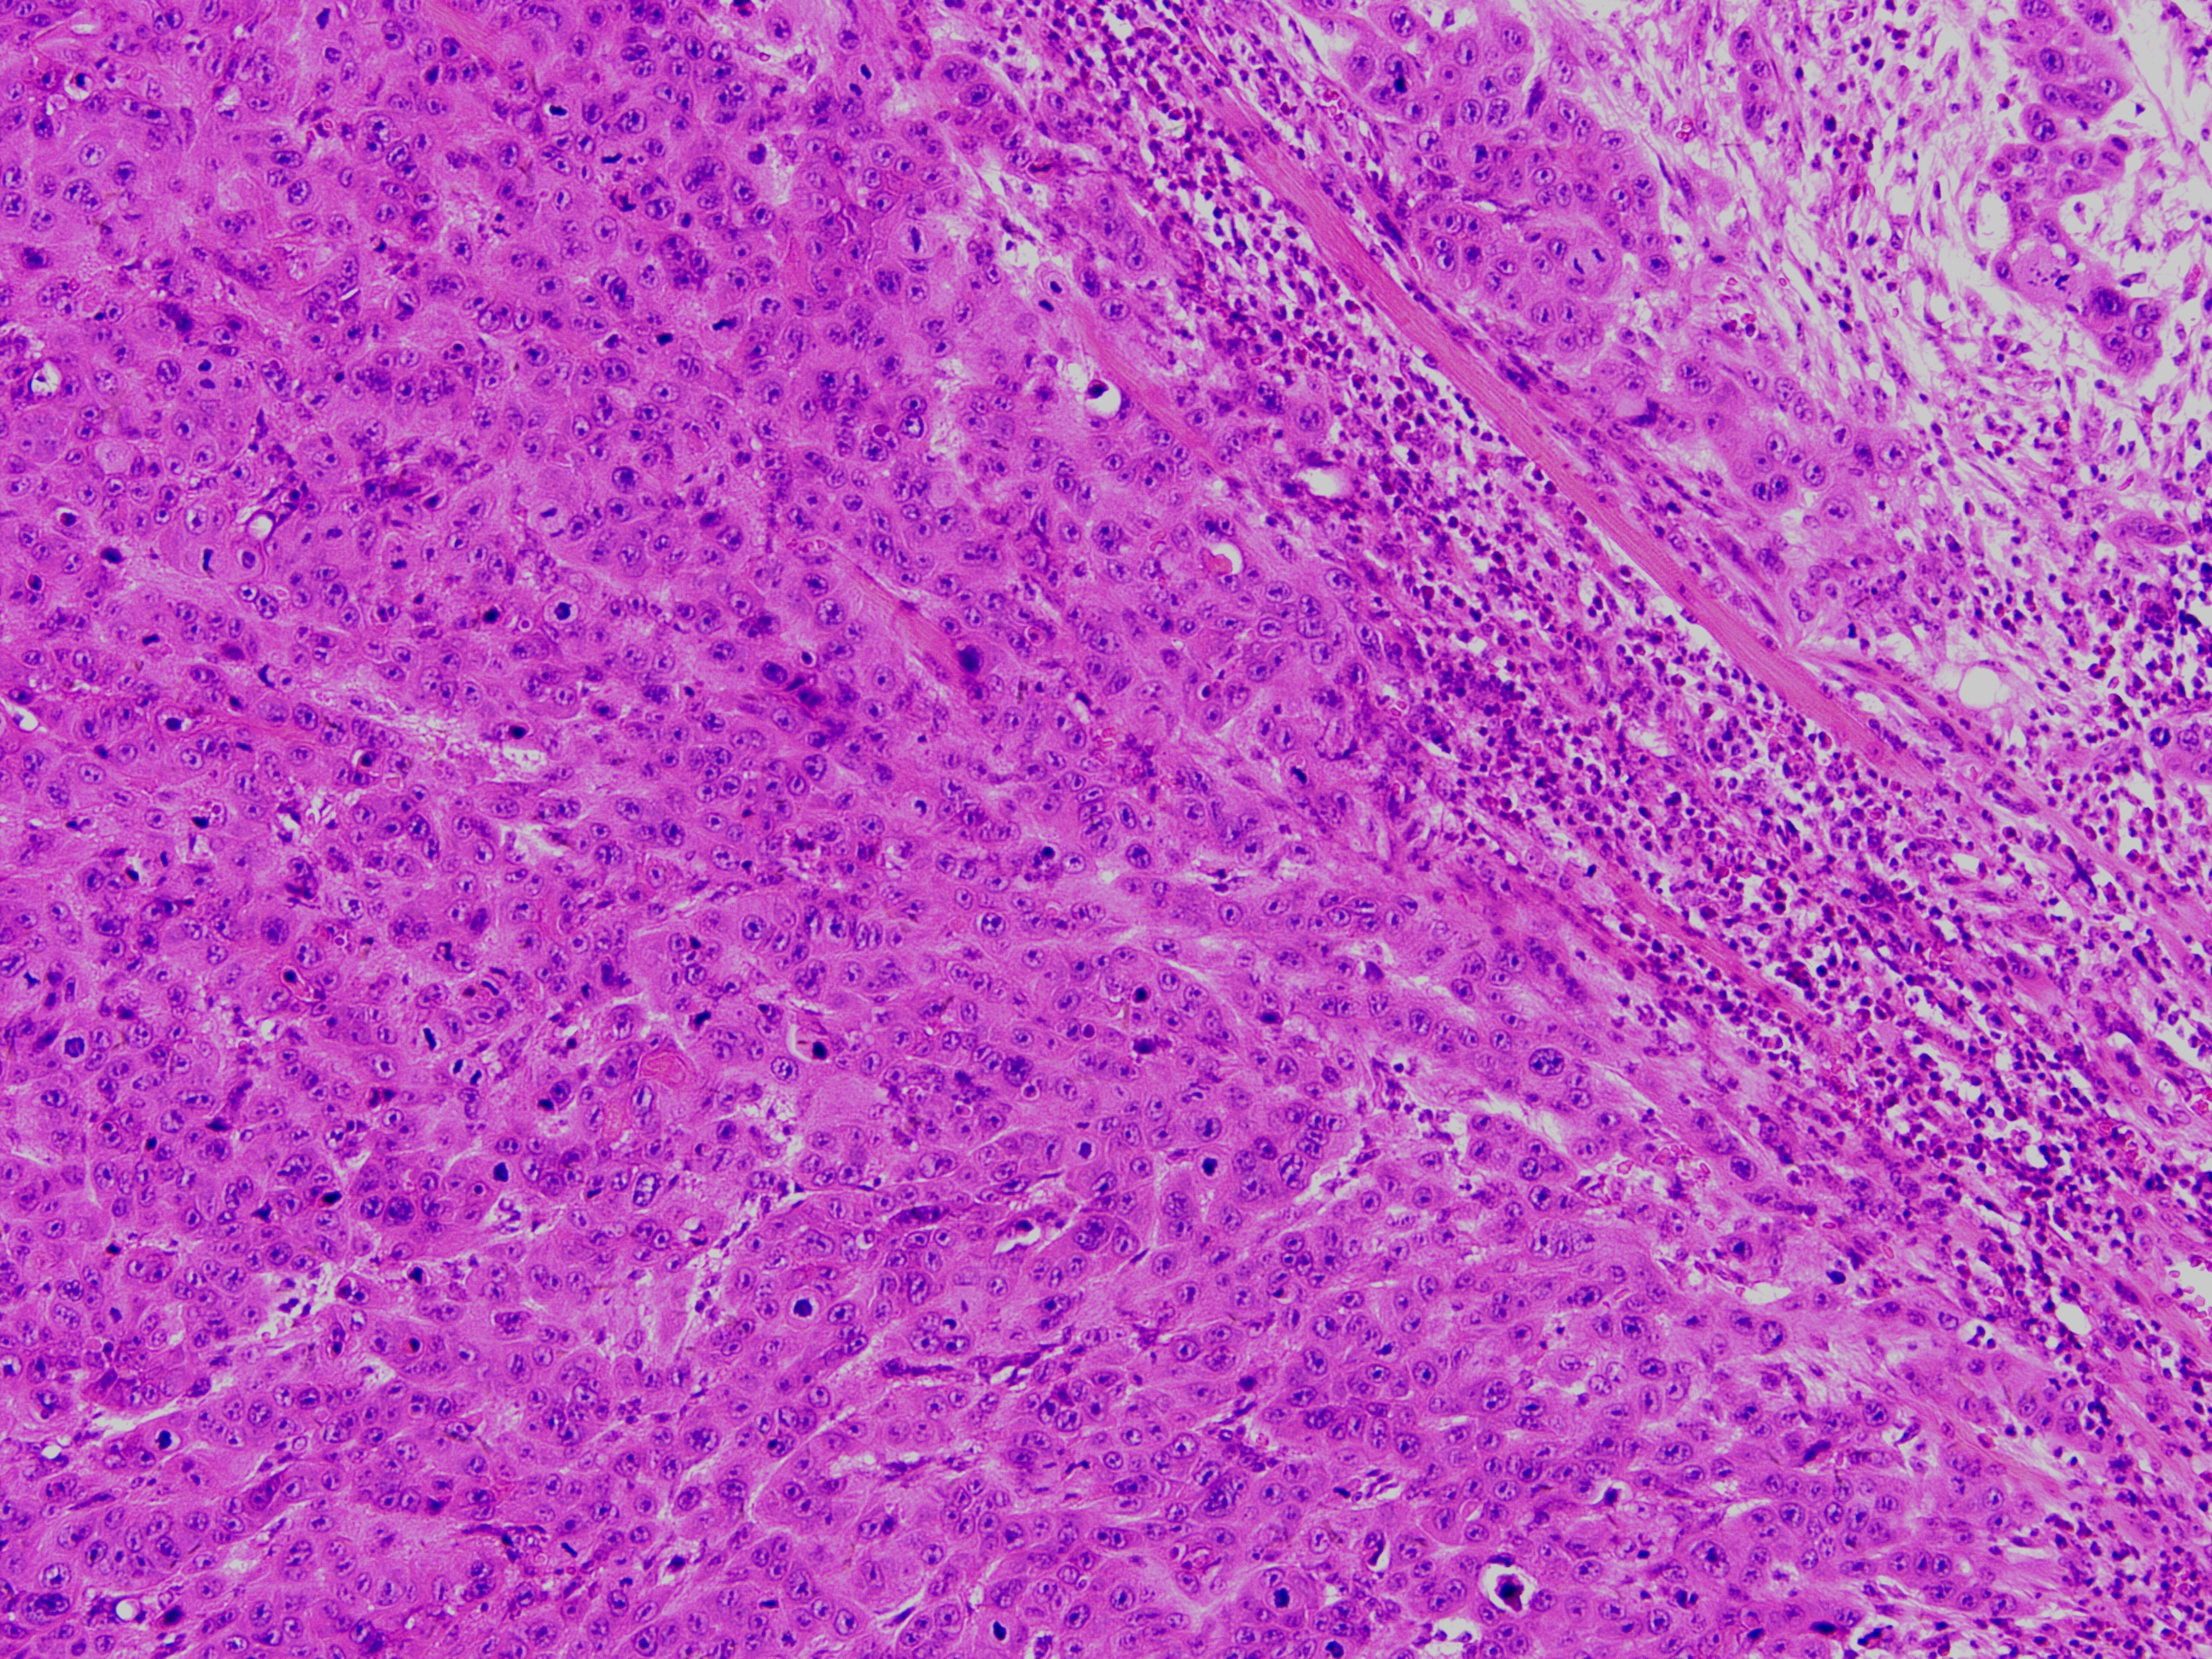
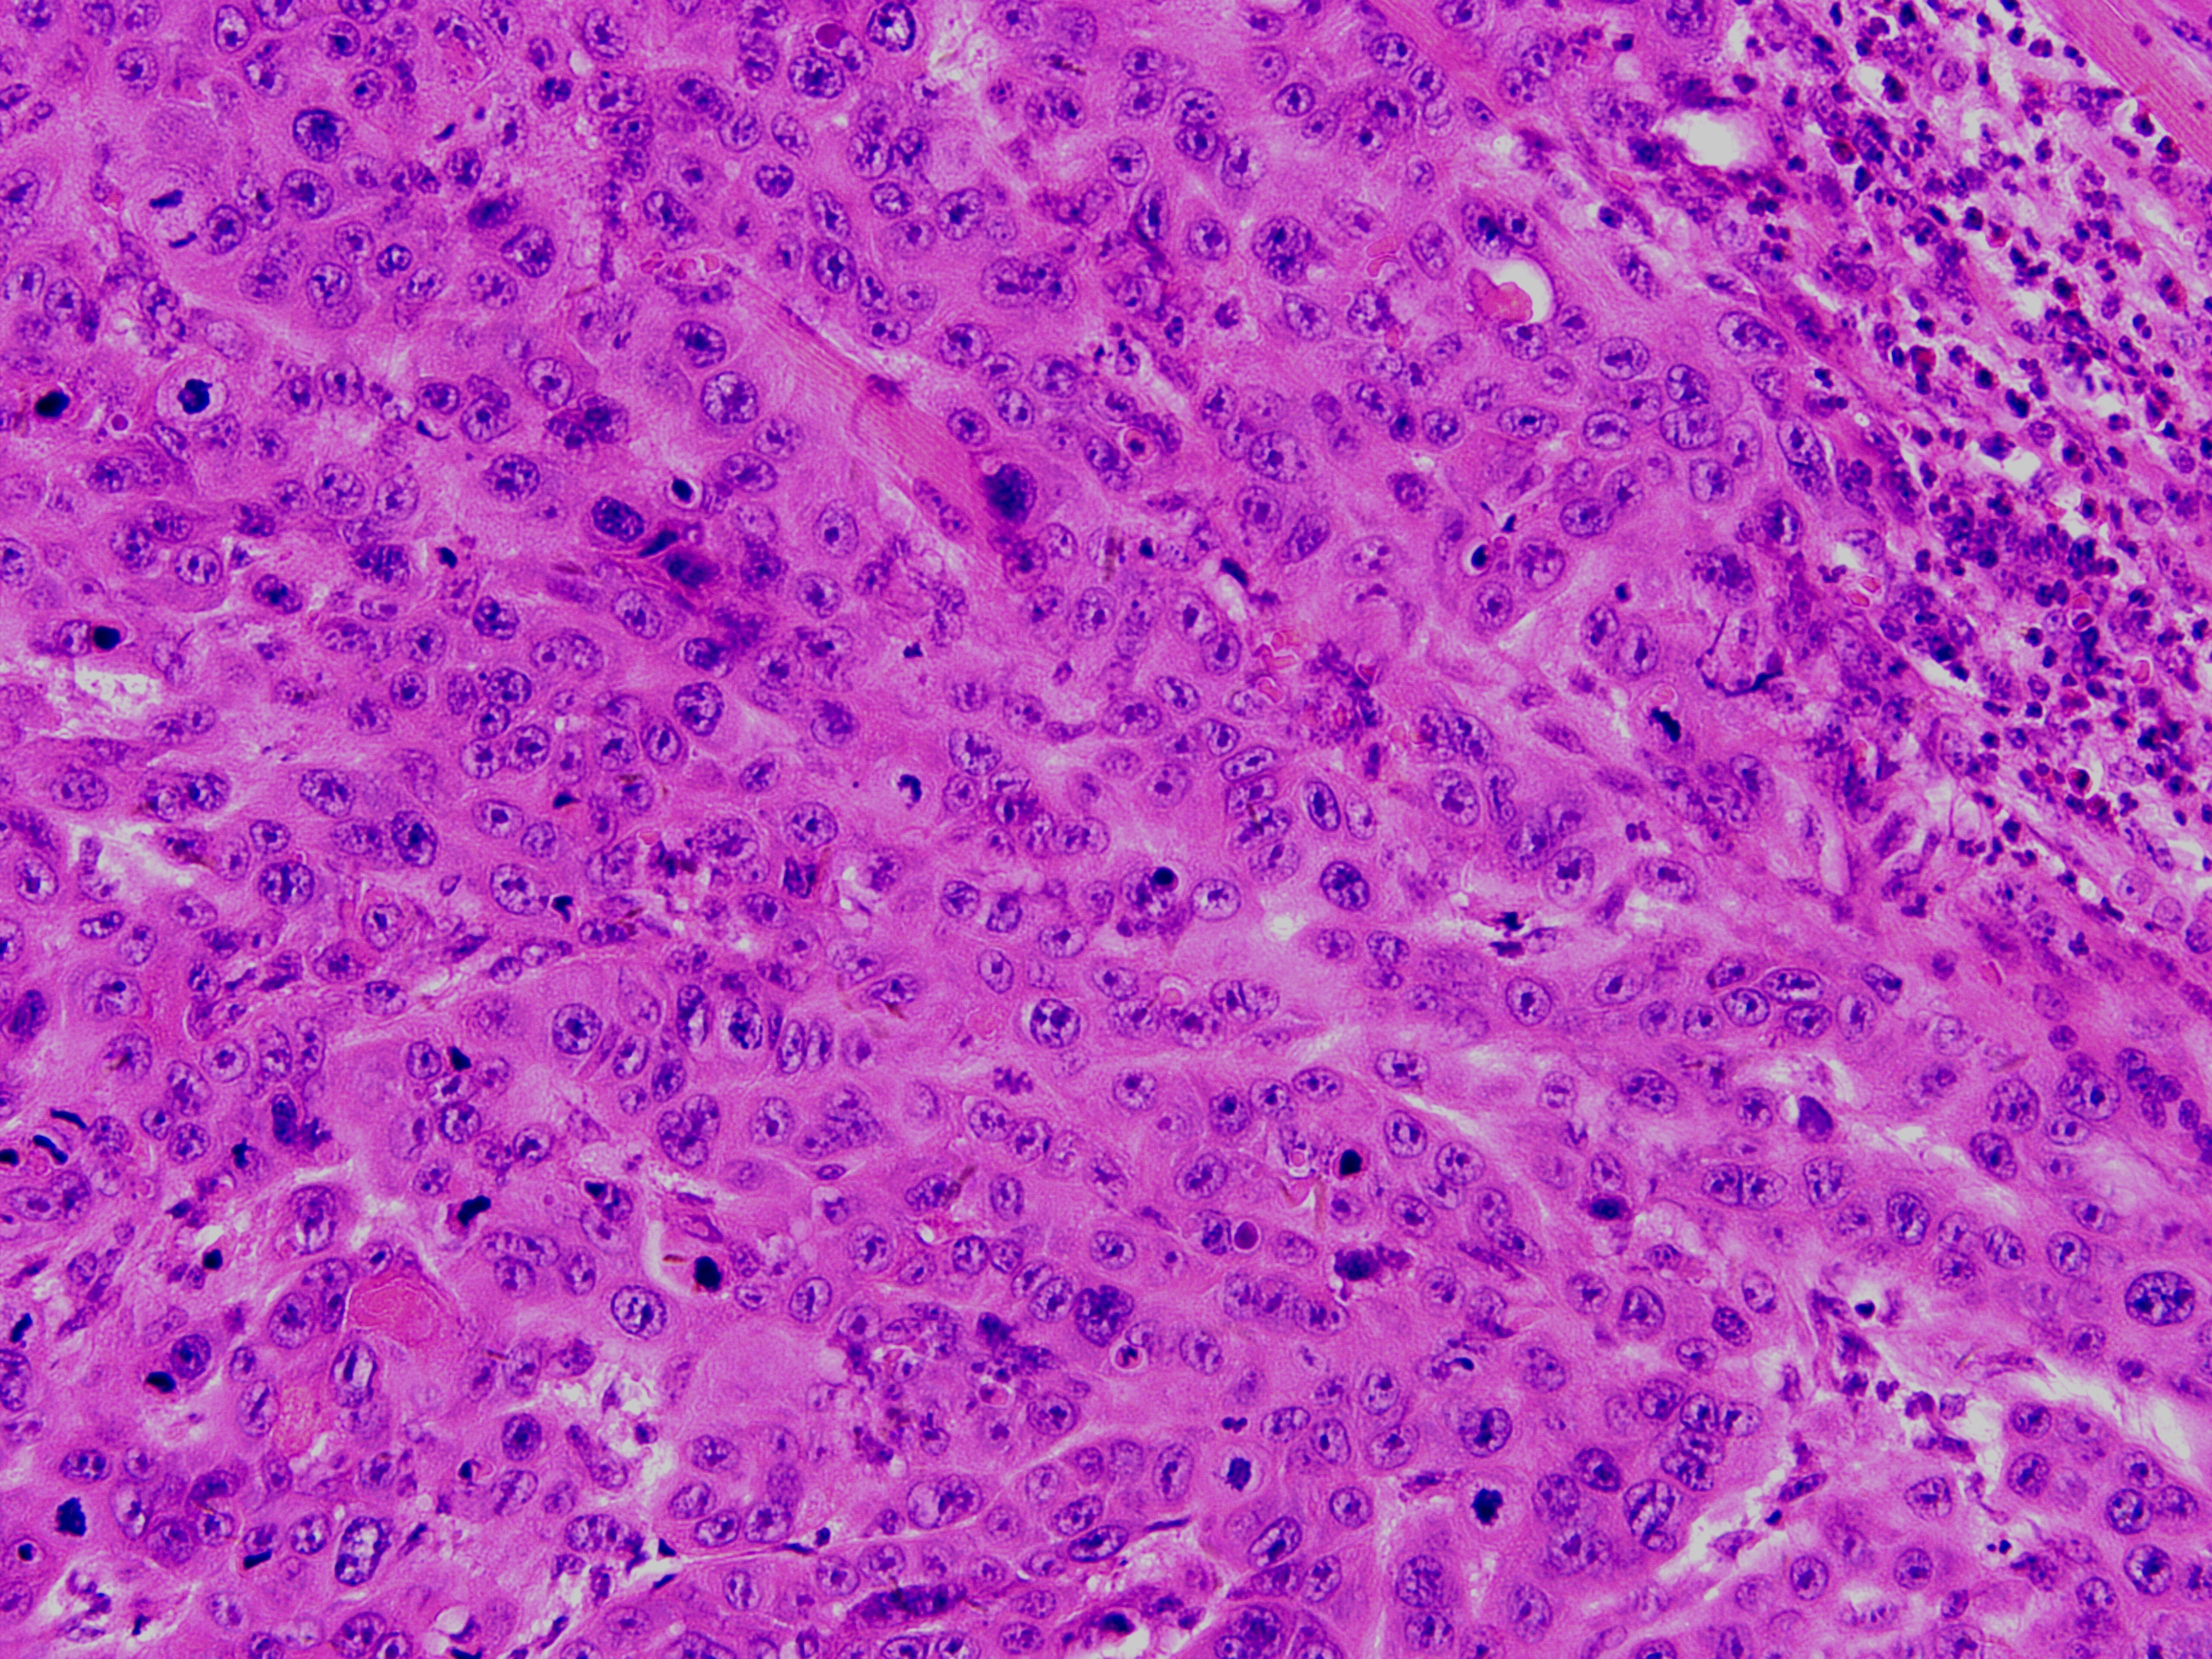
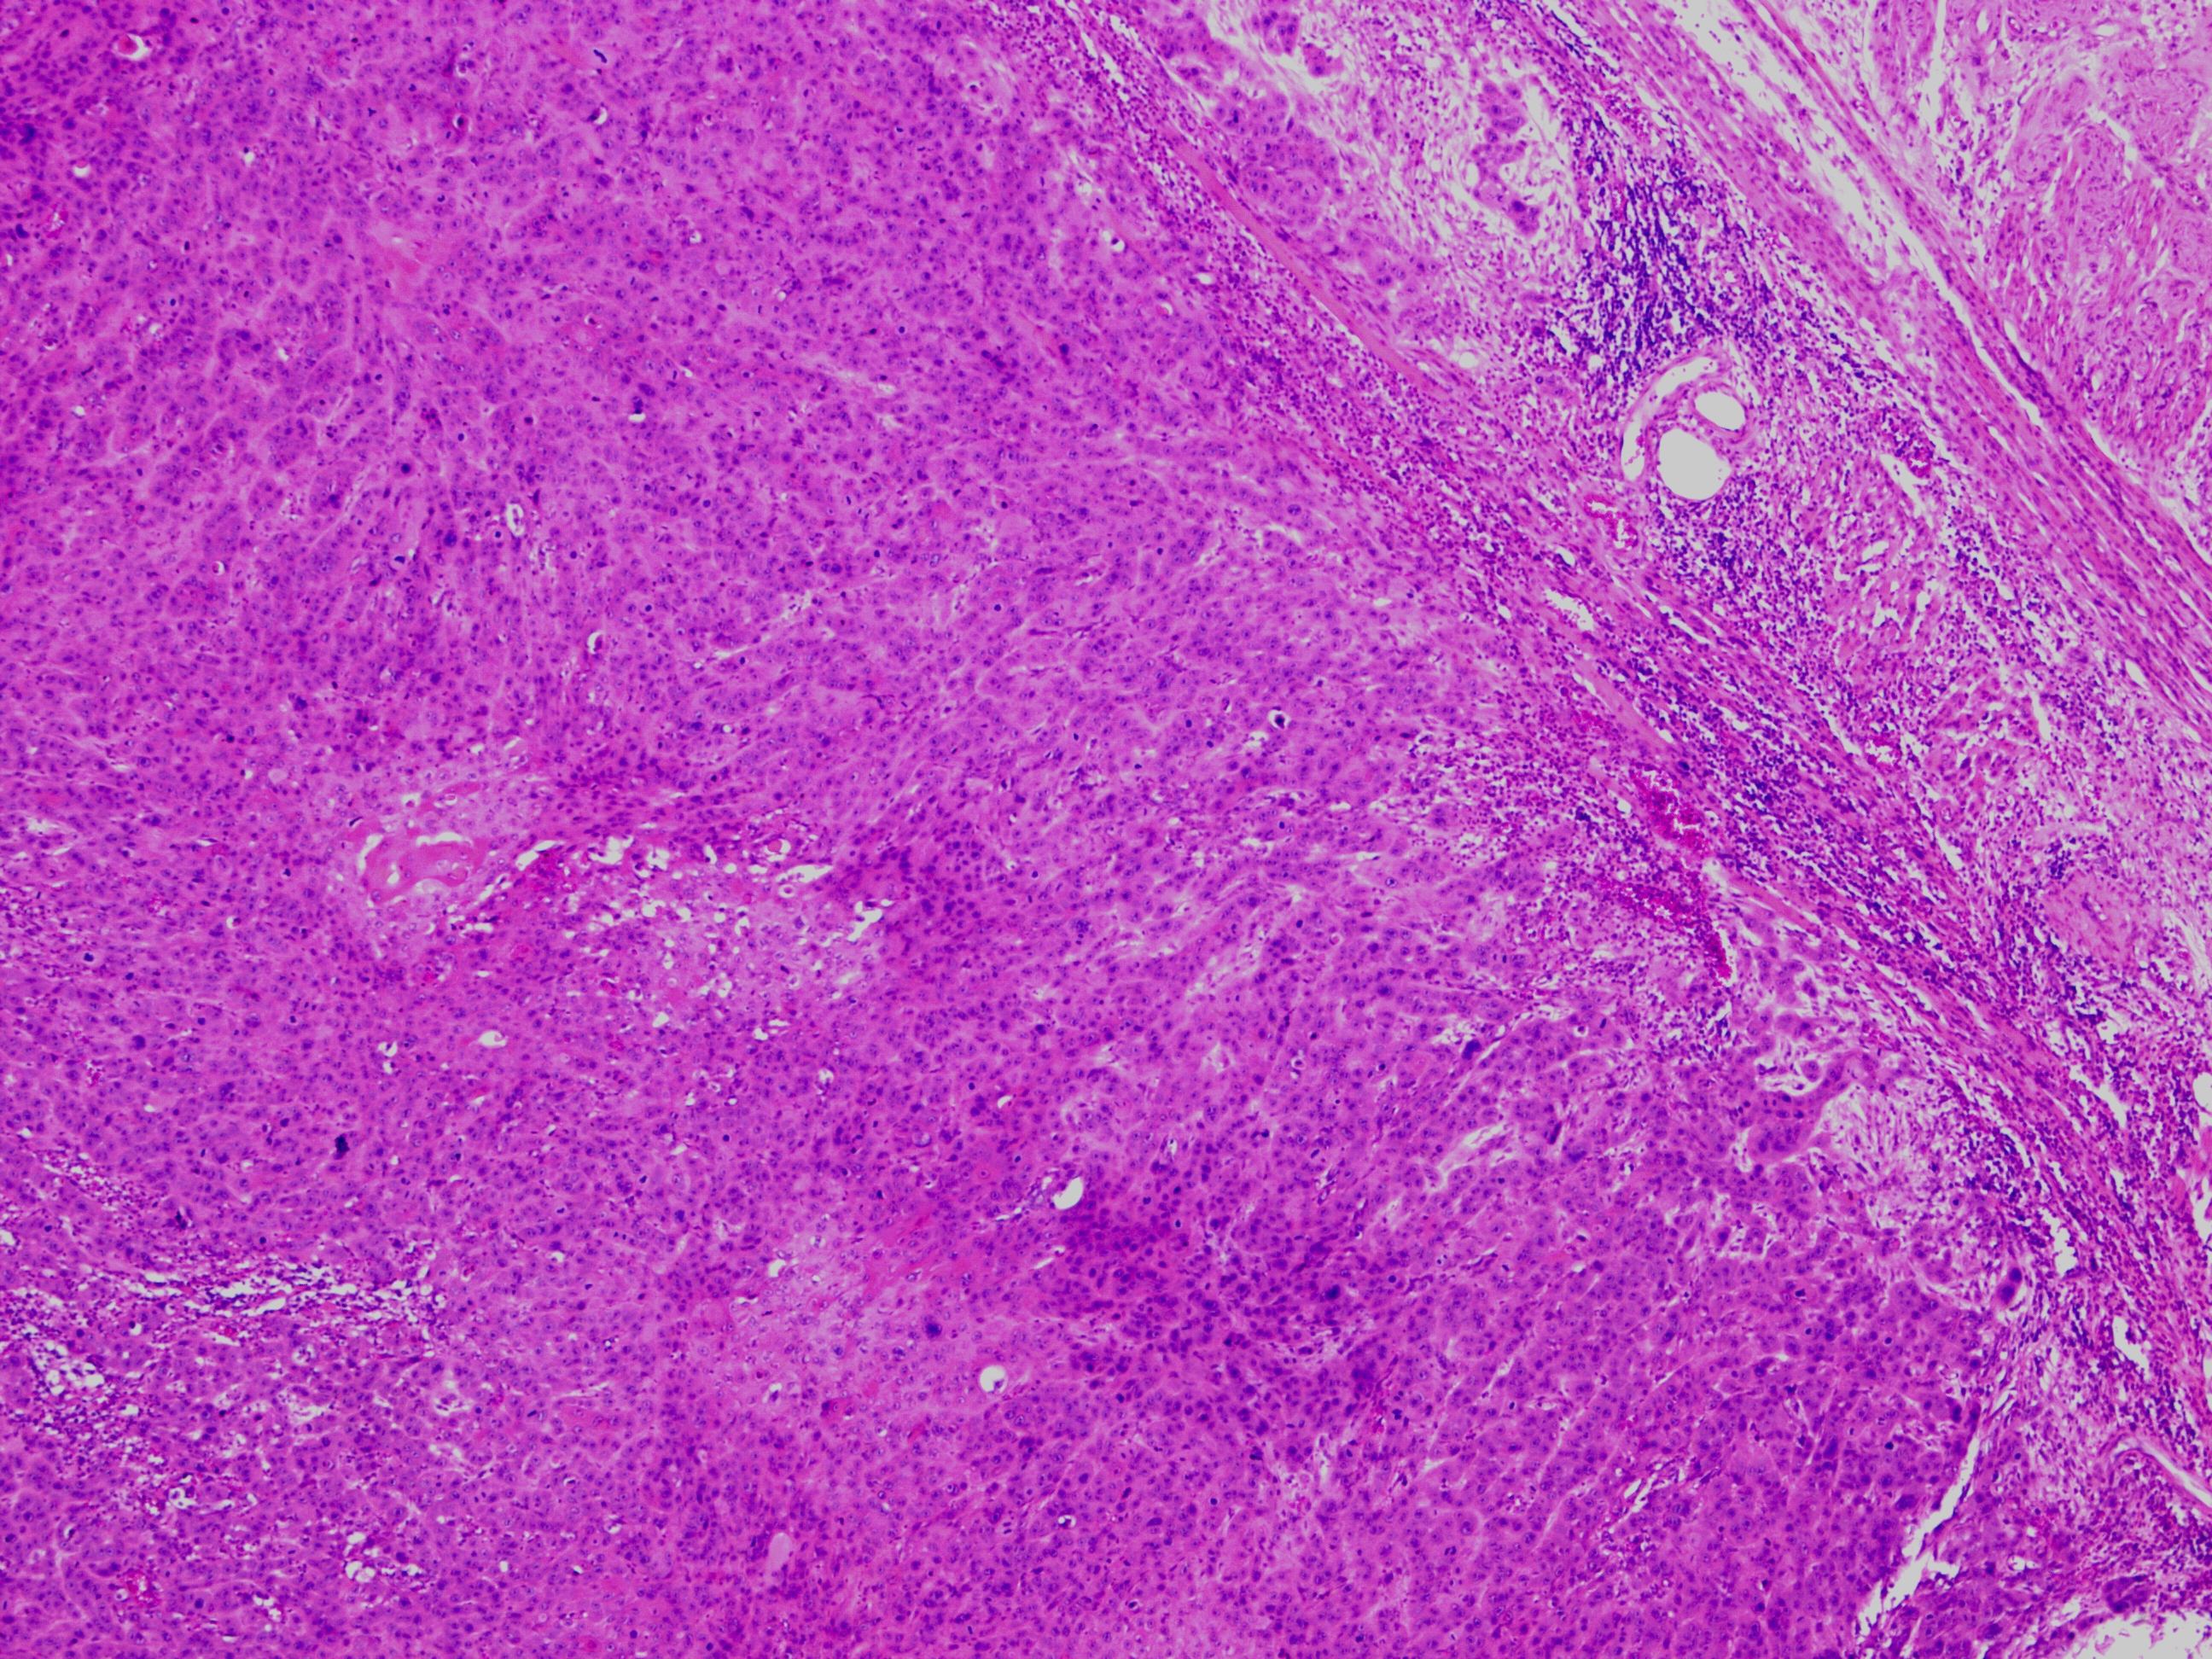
Light microscopy, hematoxylin and eosin stain, tissue from the tongue. In view is the tumor core at ×100, ×200 and ×40, in that order.
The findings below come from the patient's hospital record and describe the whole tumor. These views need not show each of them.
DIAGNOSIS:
Oral squamous cell carcinoma, moderately differentiated.
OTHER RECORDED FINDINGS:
The patient's record lists metastasis to head and neck lymph nodes. There is no record of perineural invasion or intravascular tumor emboli. The surgical margin was clear of tumor.